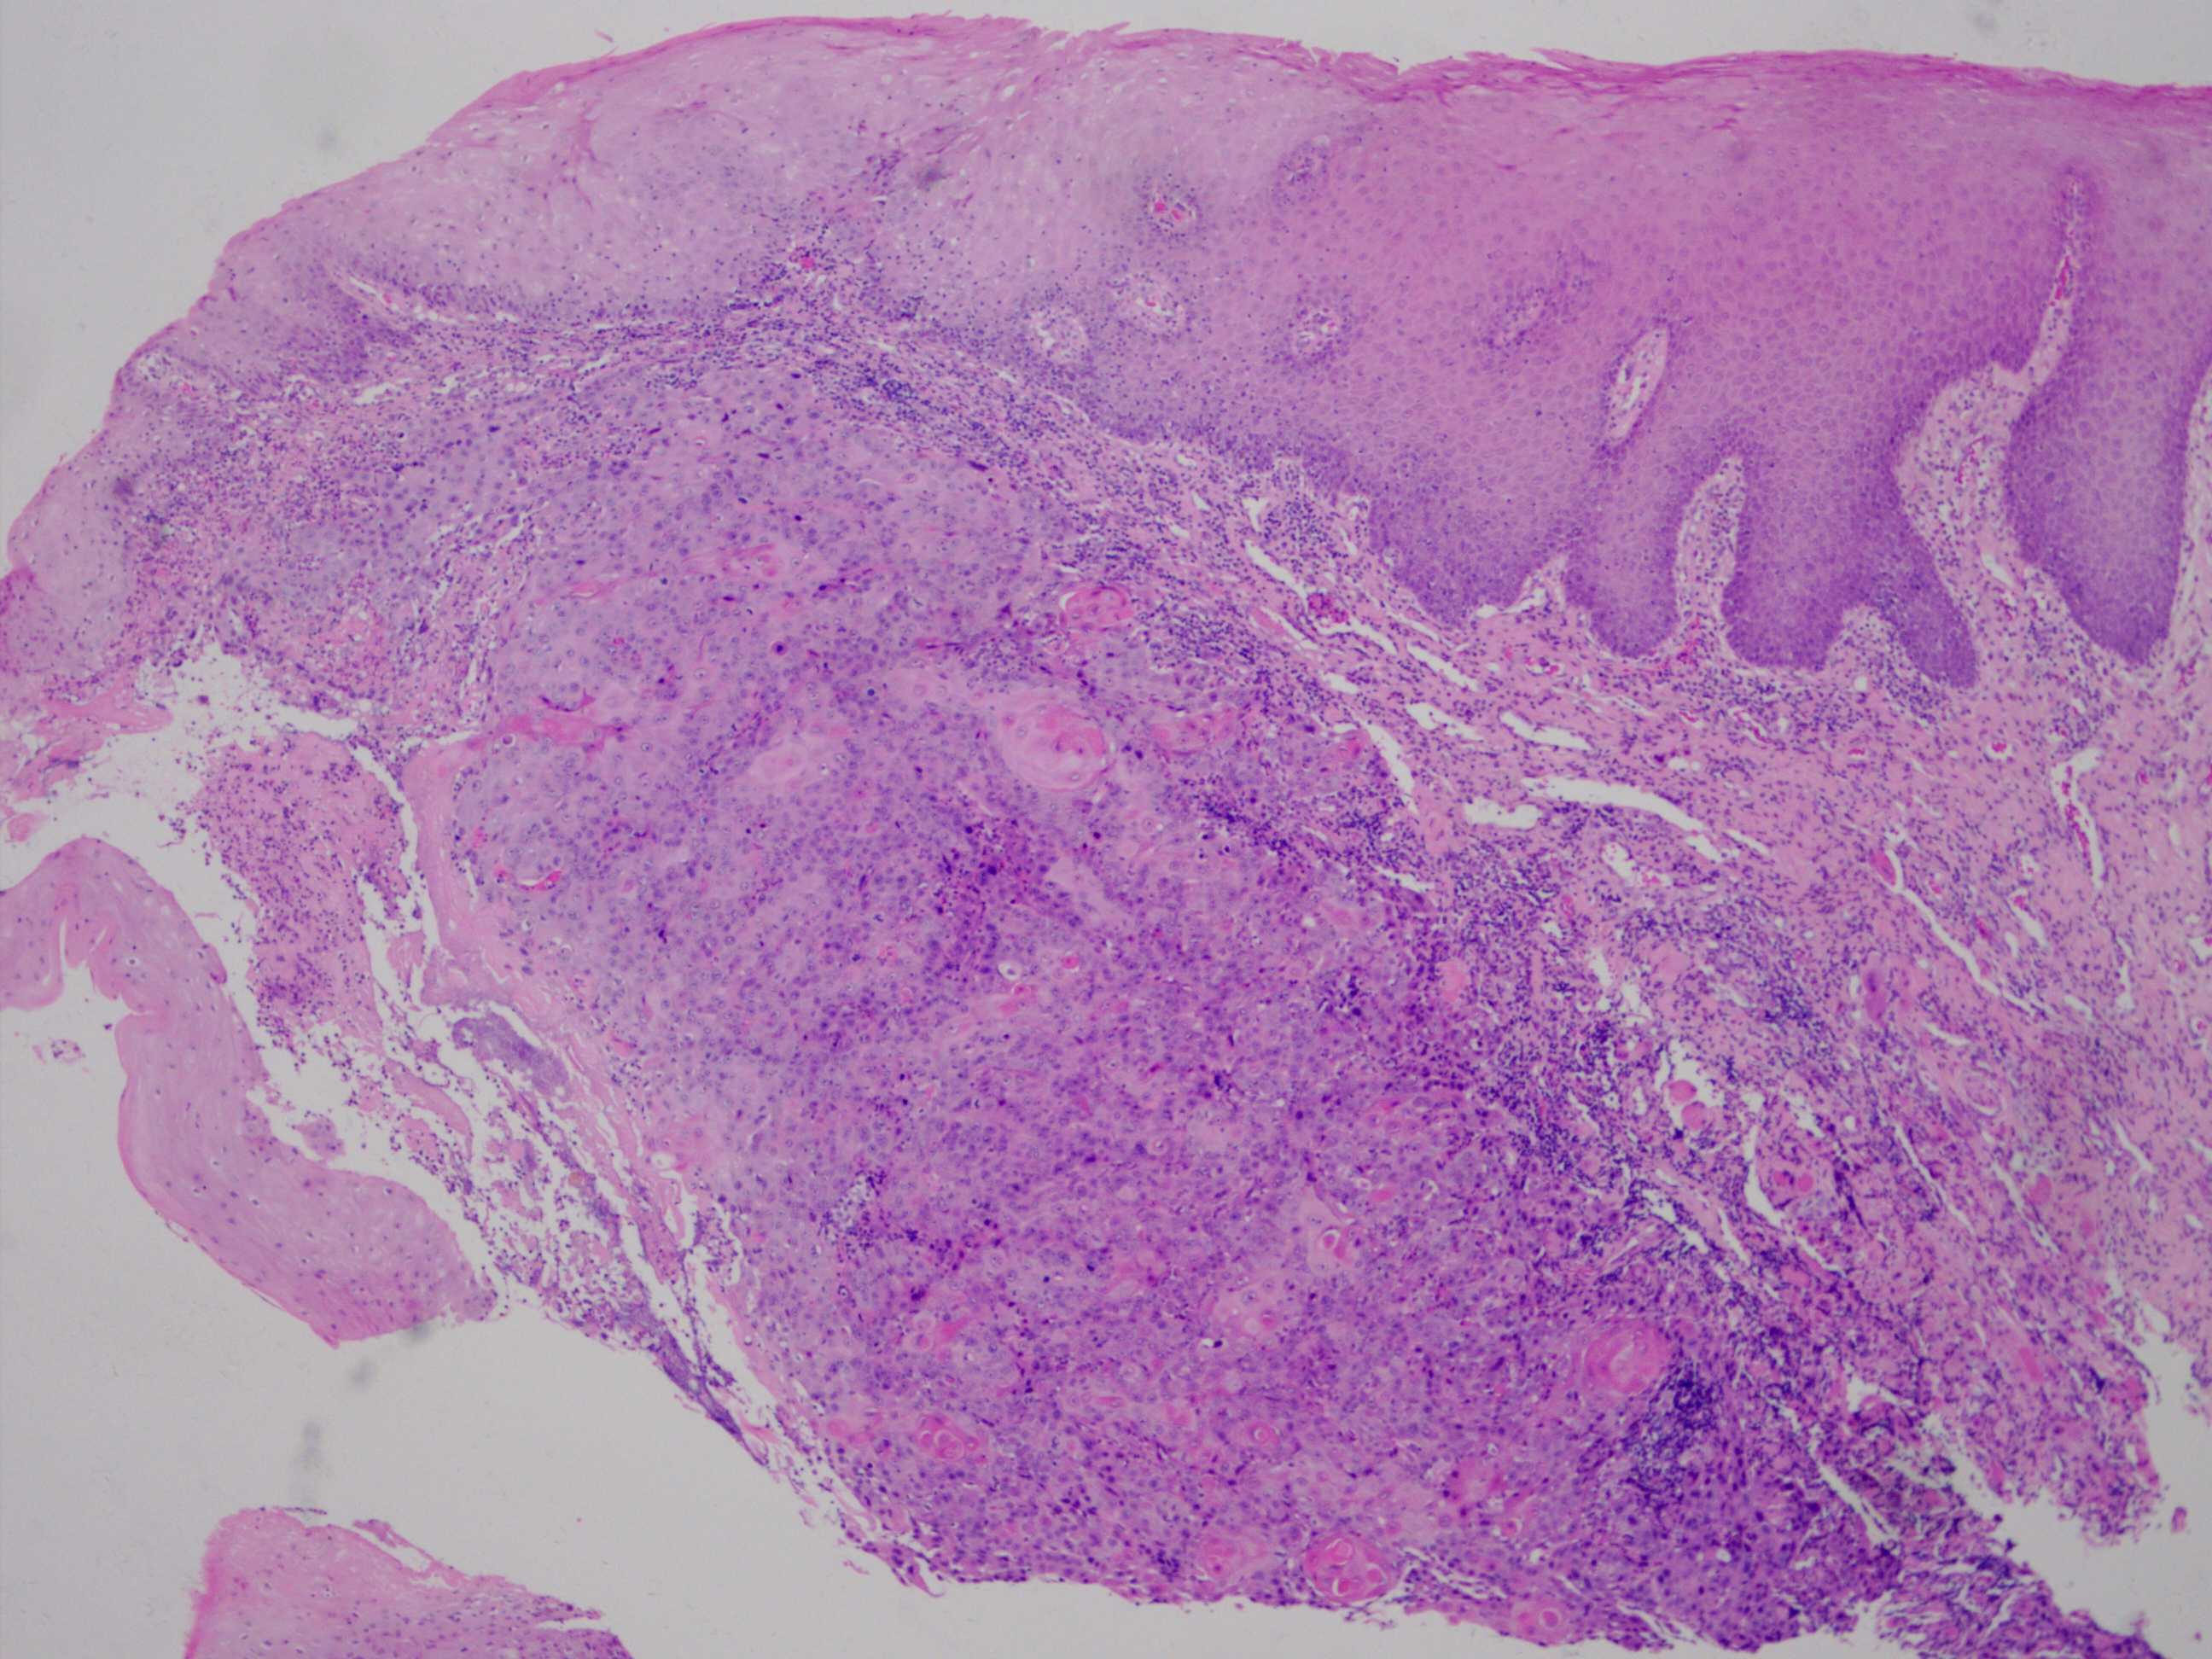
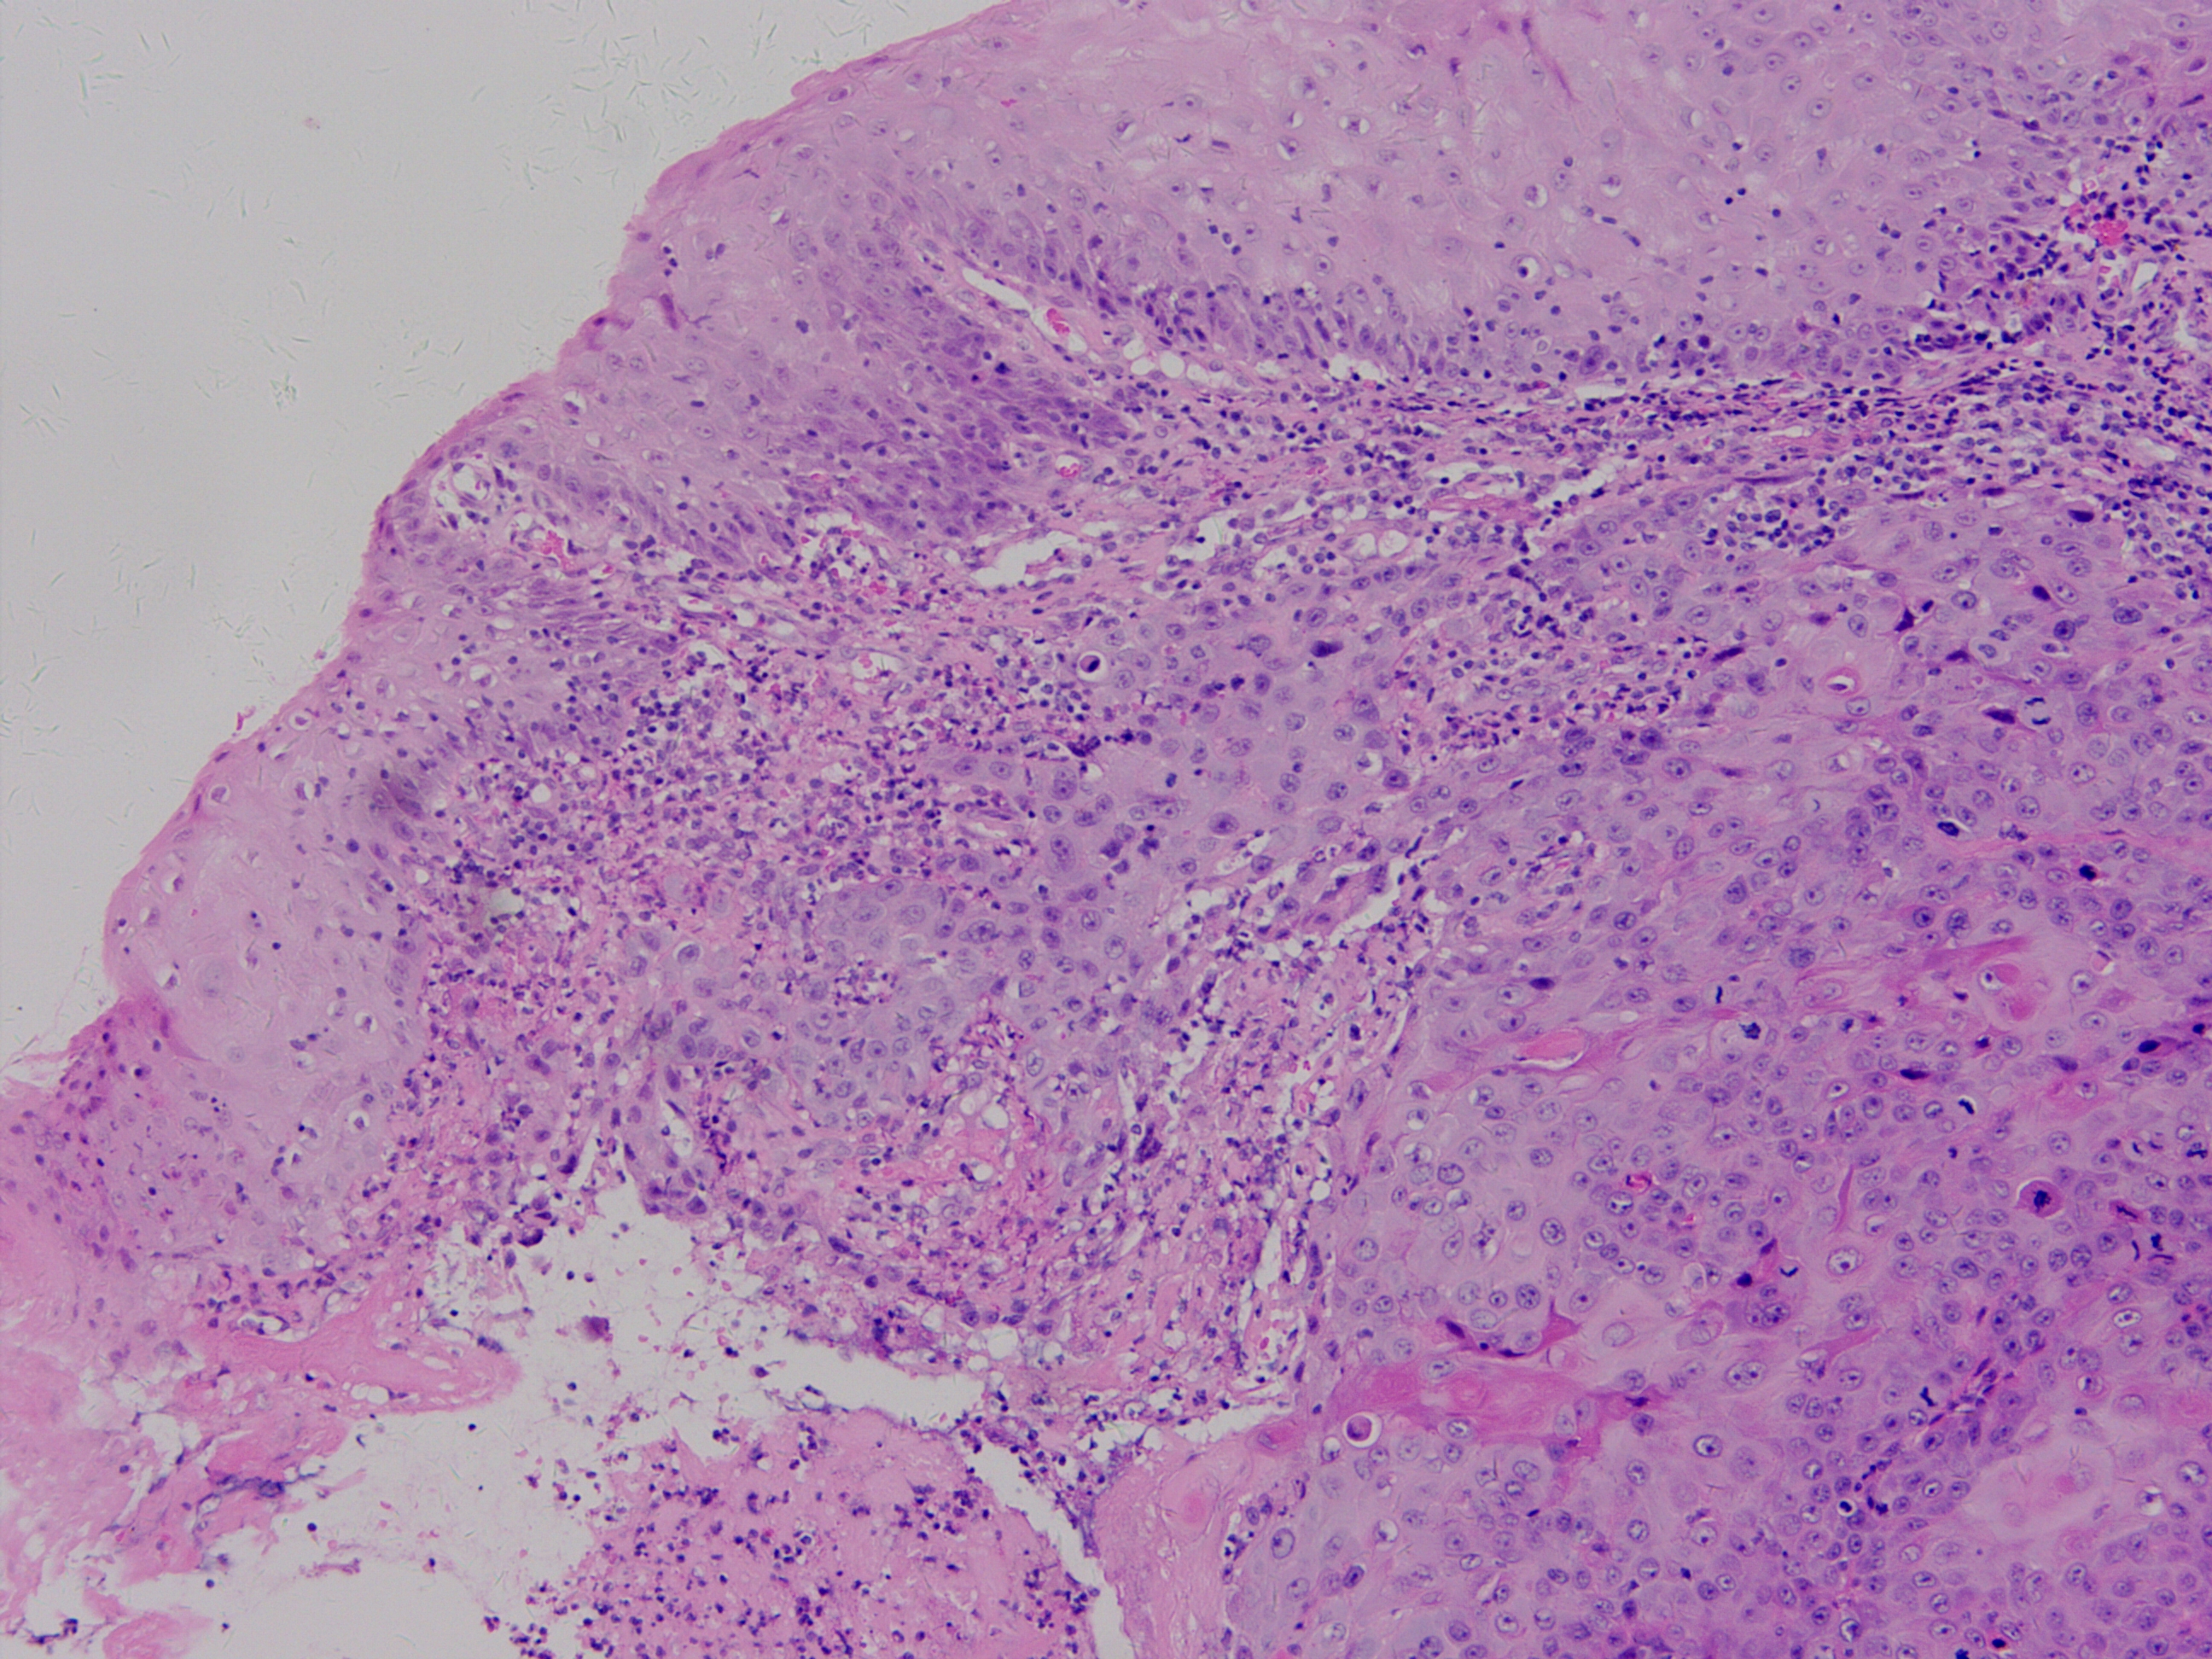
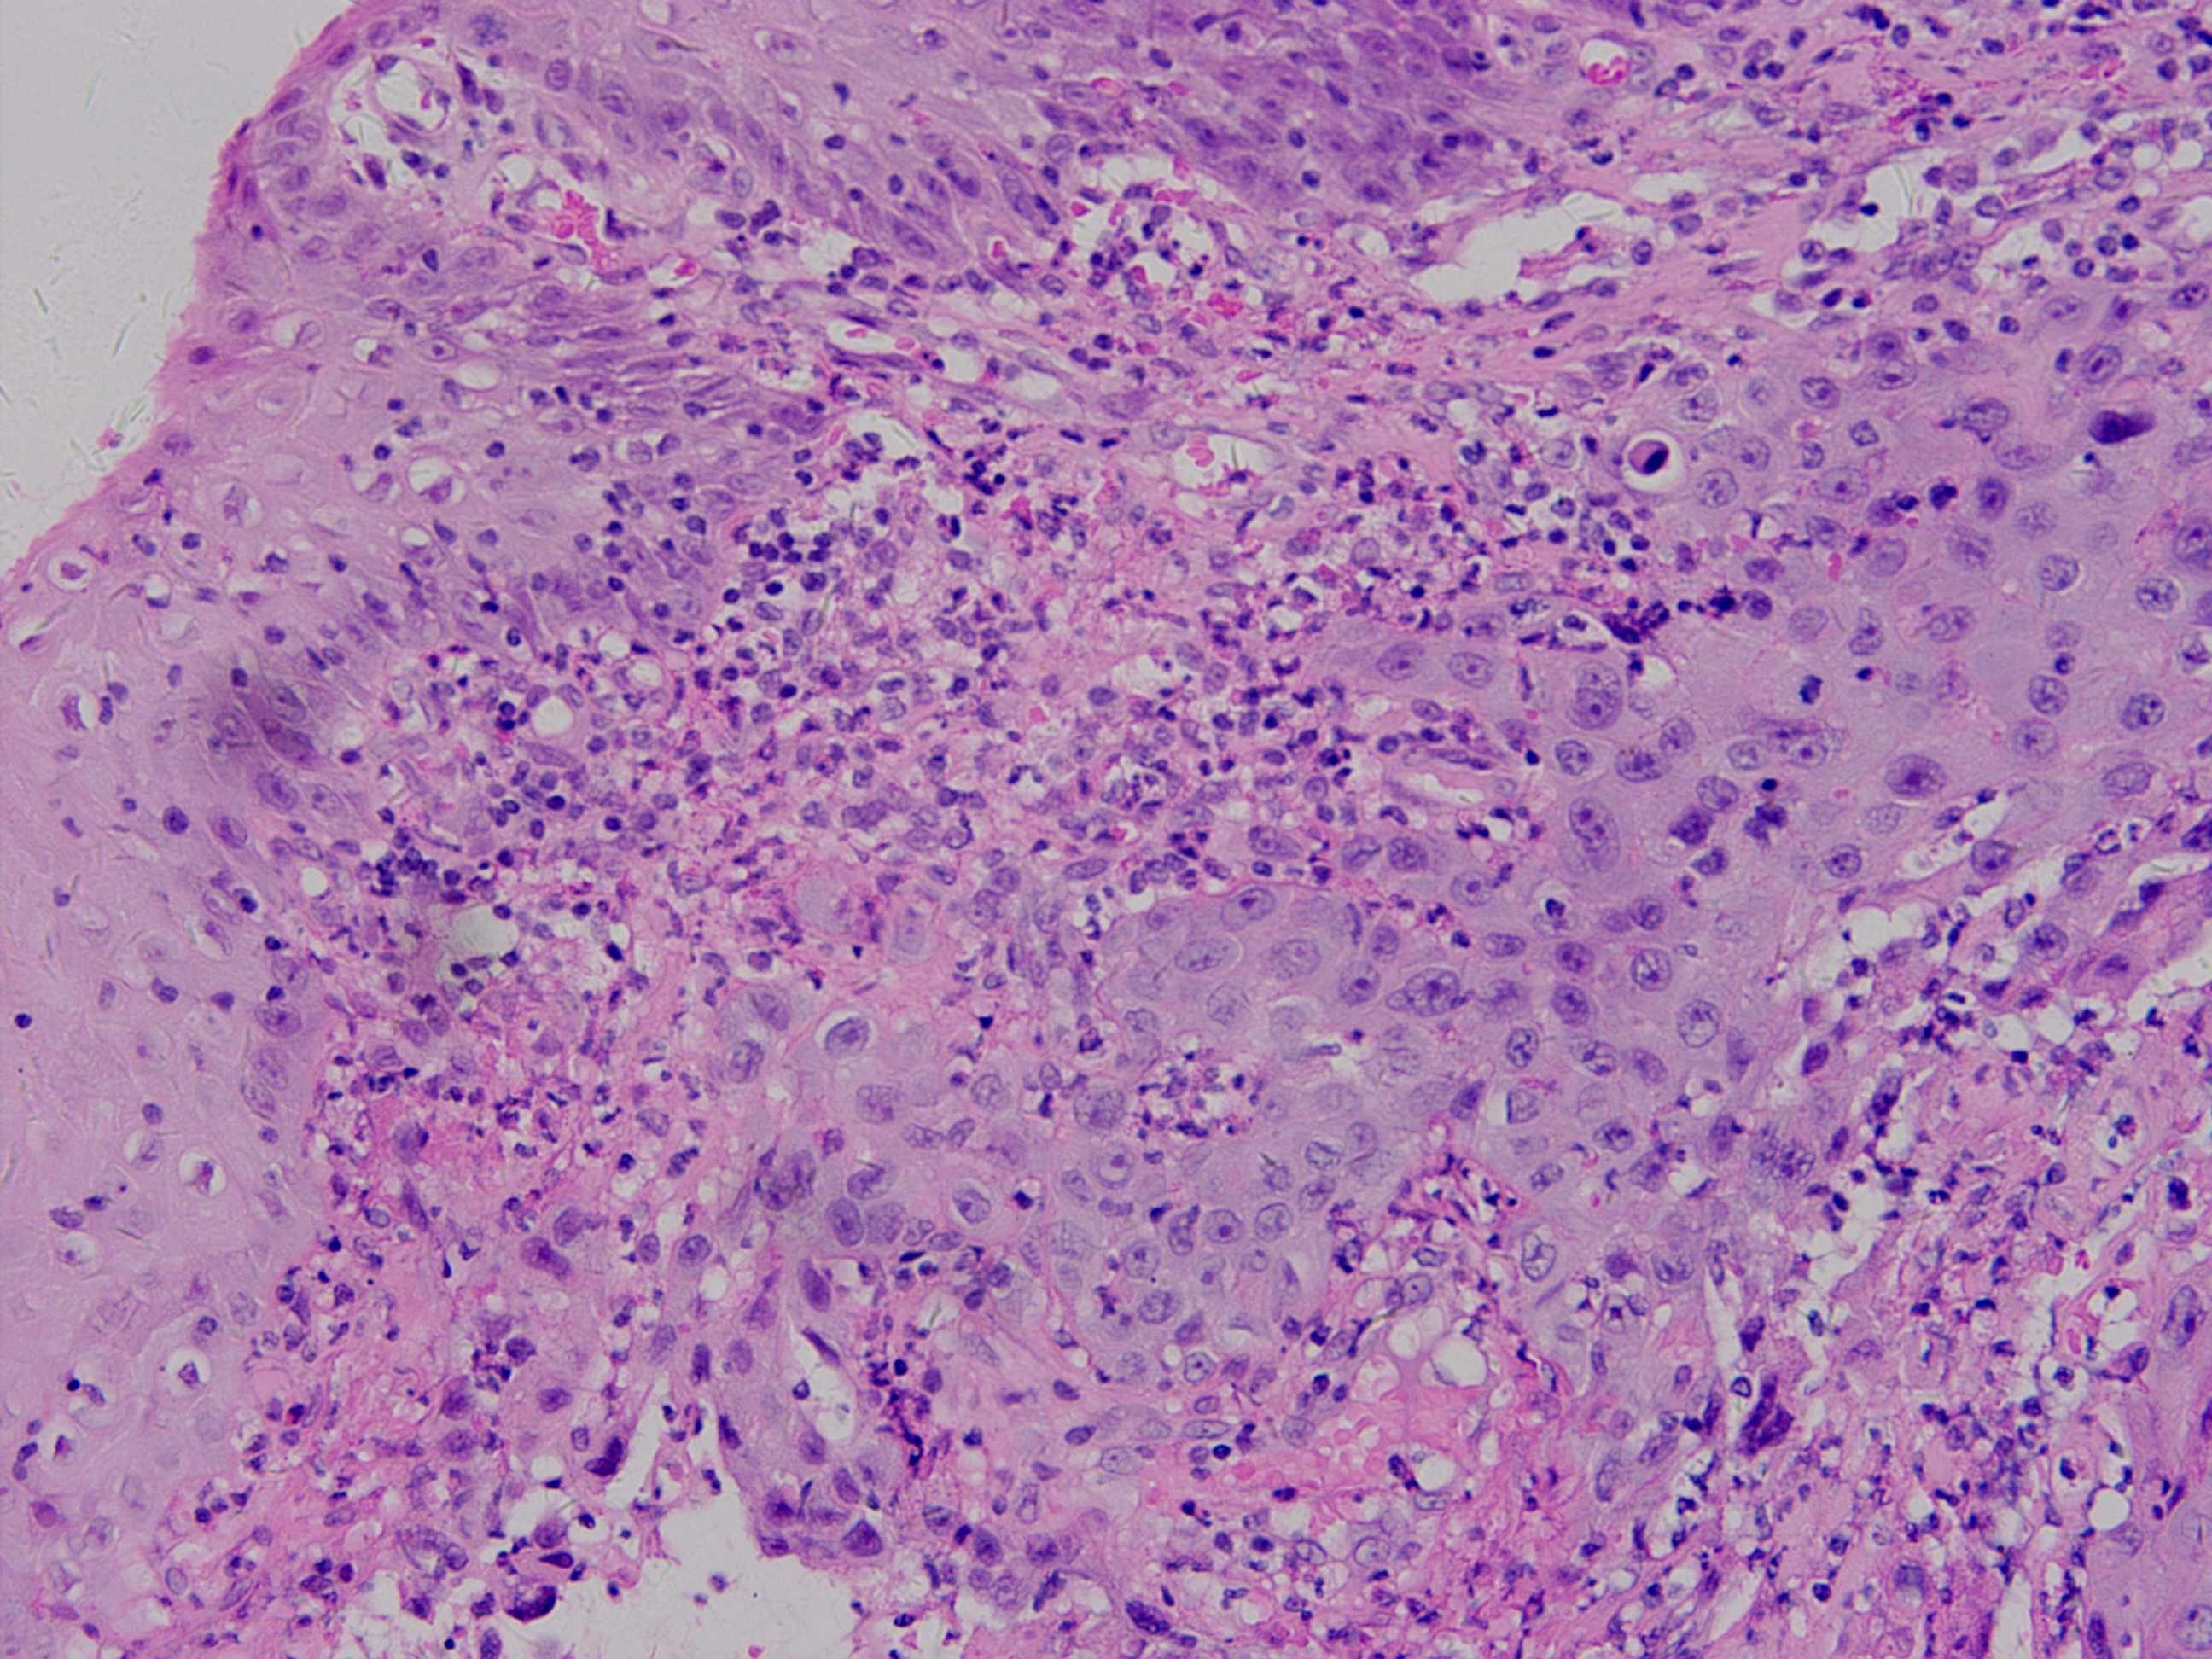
Three microscope photos at ×40, ×100 and ×200, in that order: a lesion removed from the tongue, stained with H&E, showing the lesion.
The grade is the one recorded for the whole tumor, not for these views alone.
The tumor was diagnosed as squamous cell carcinoma (SCC), moderately differentiated.